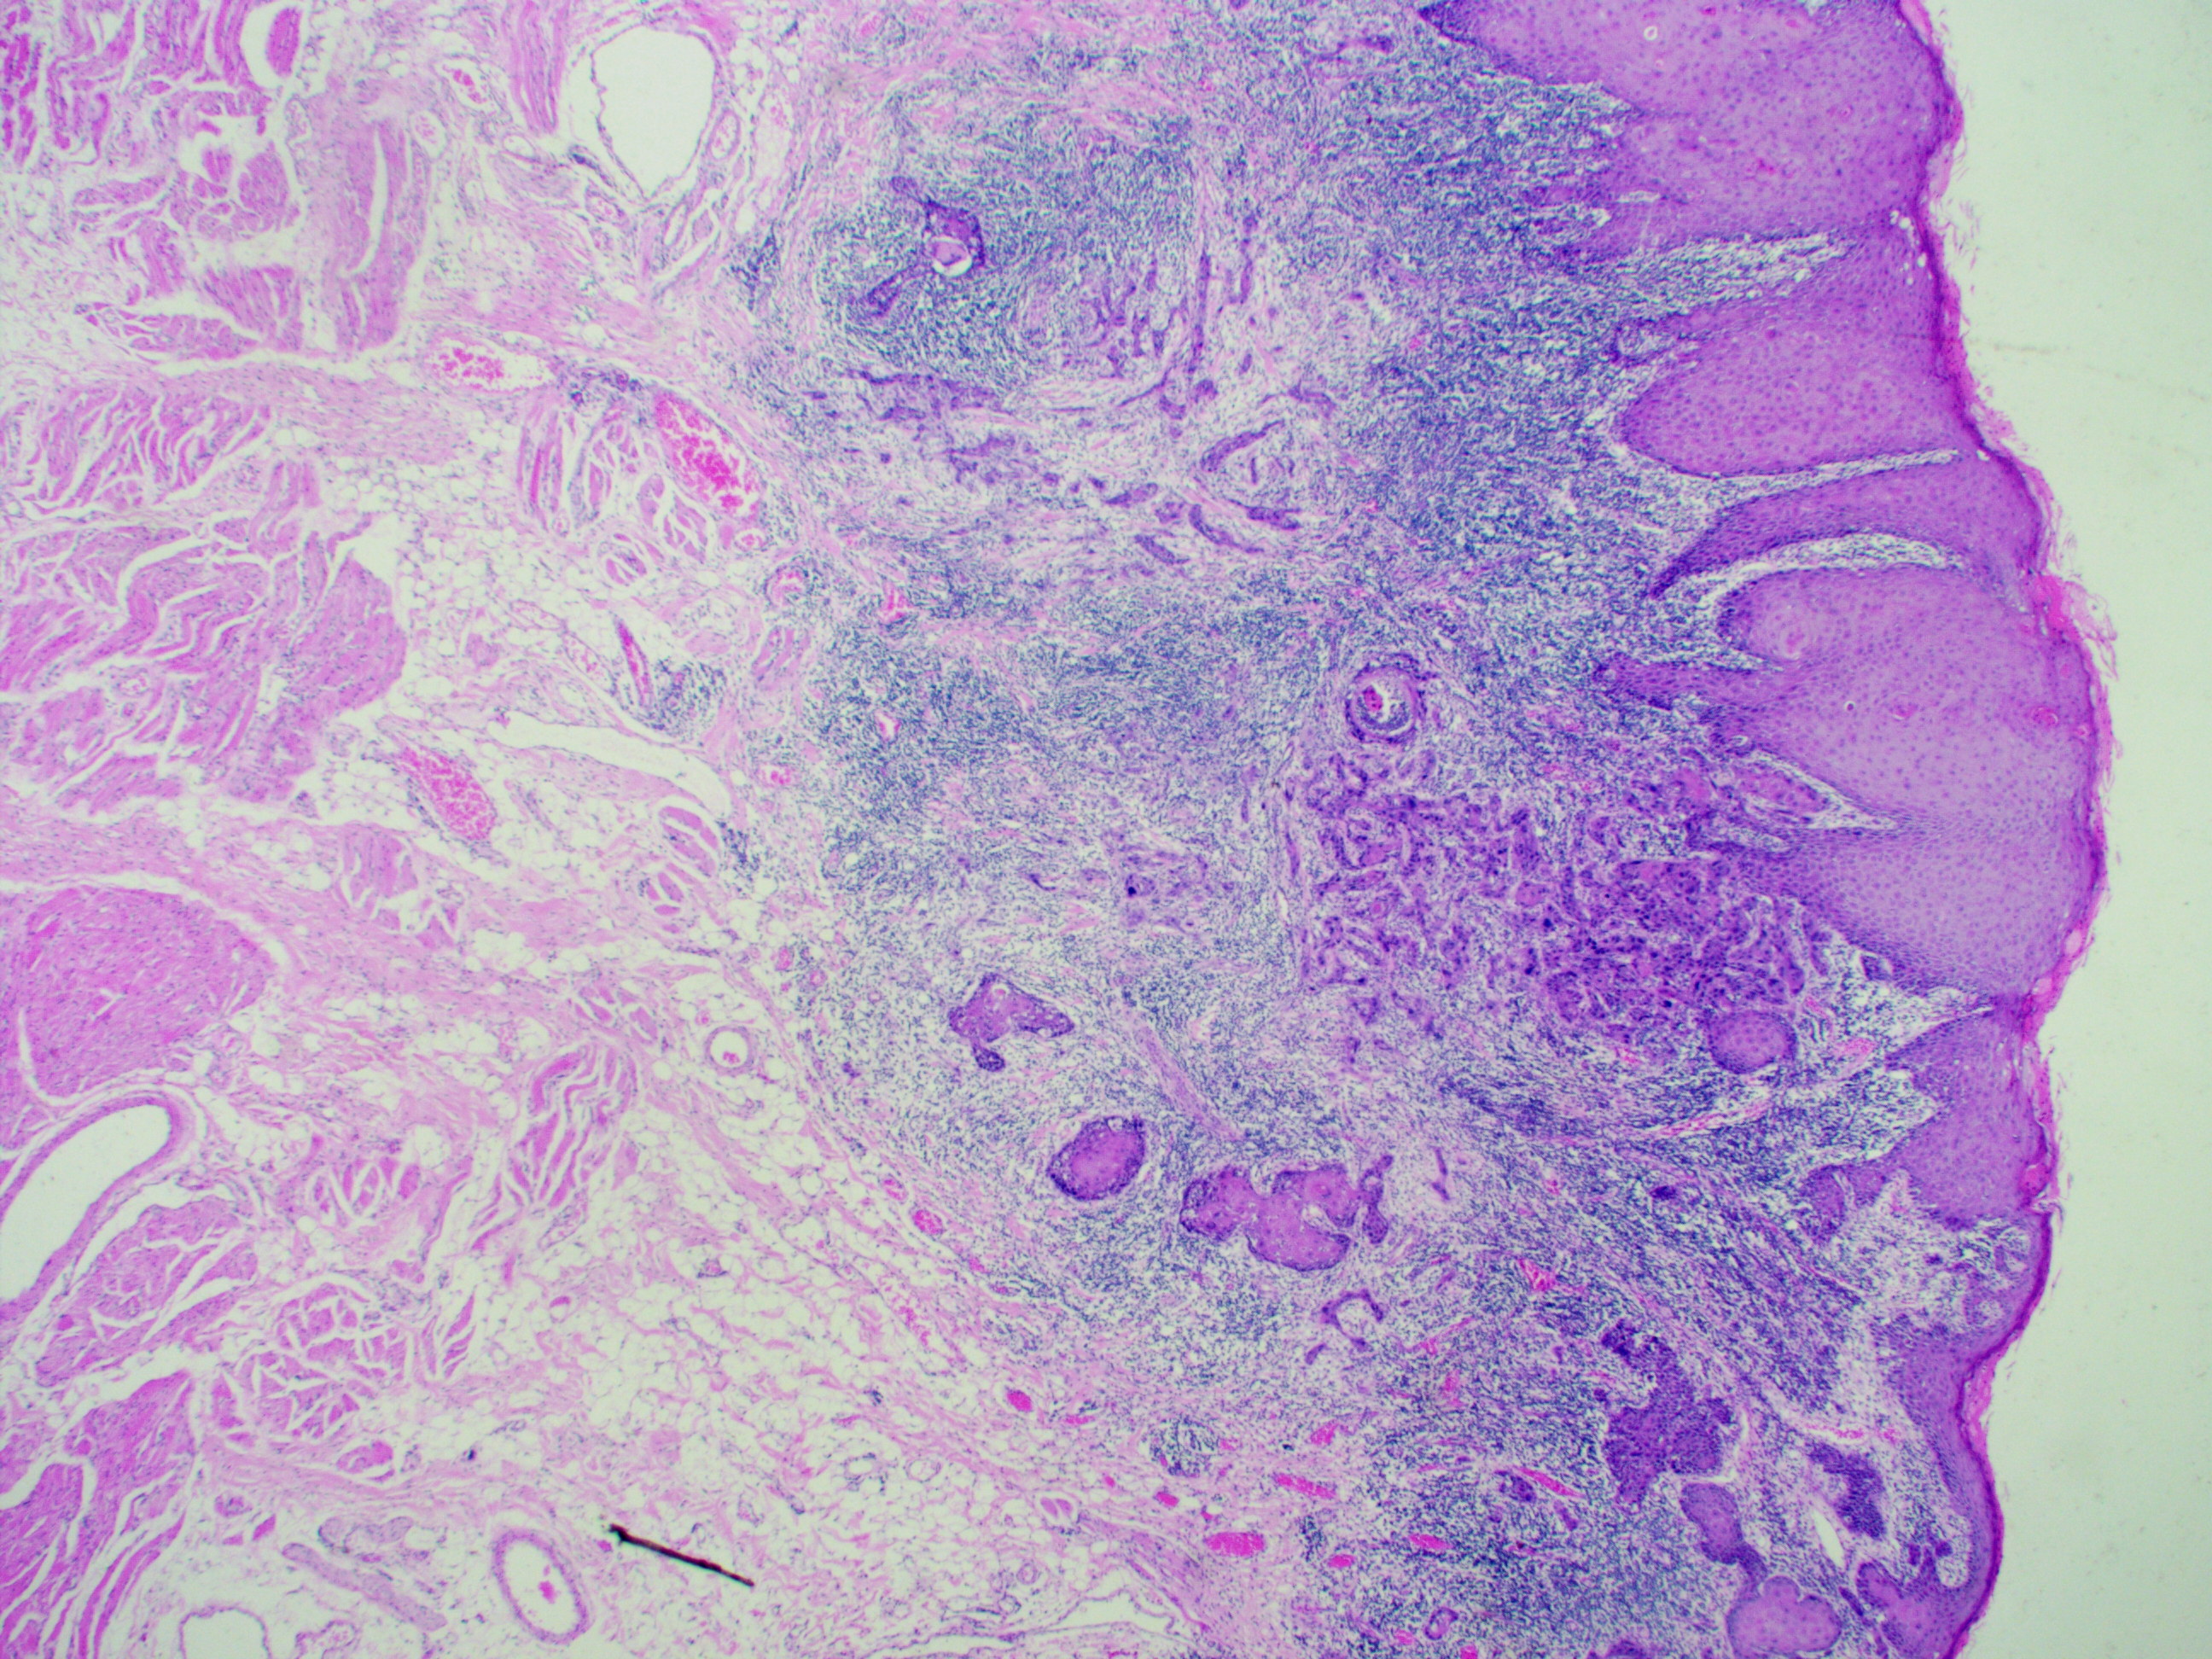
View 1: 2x objective.
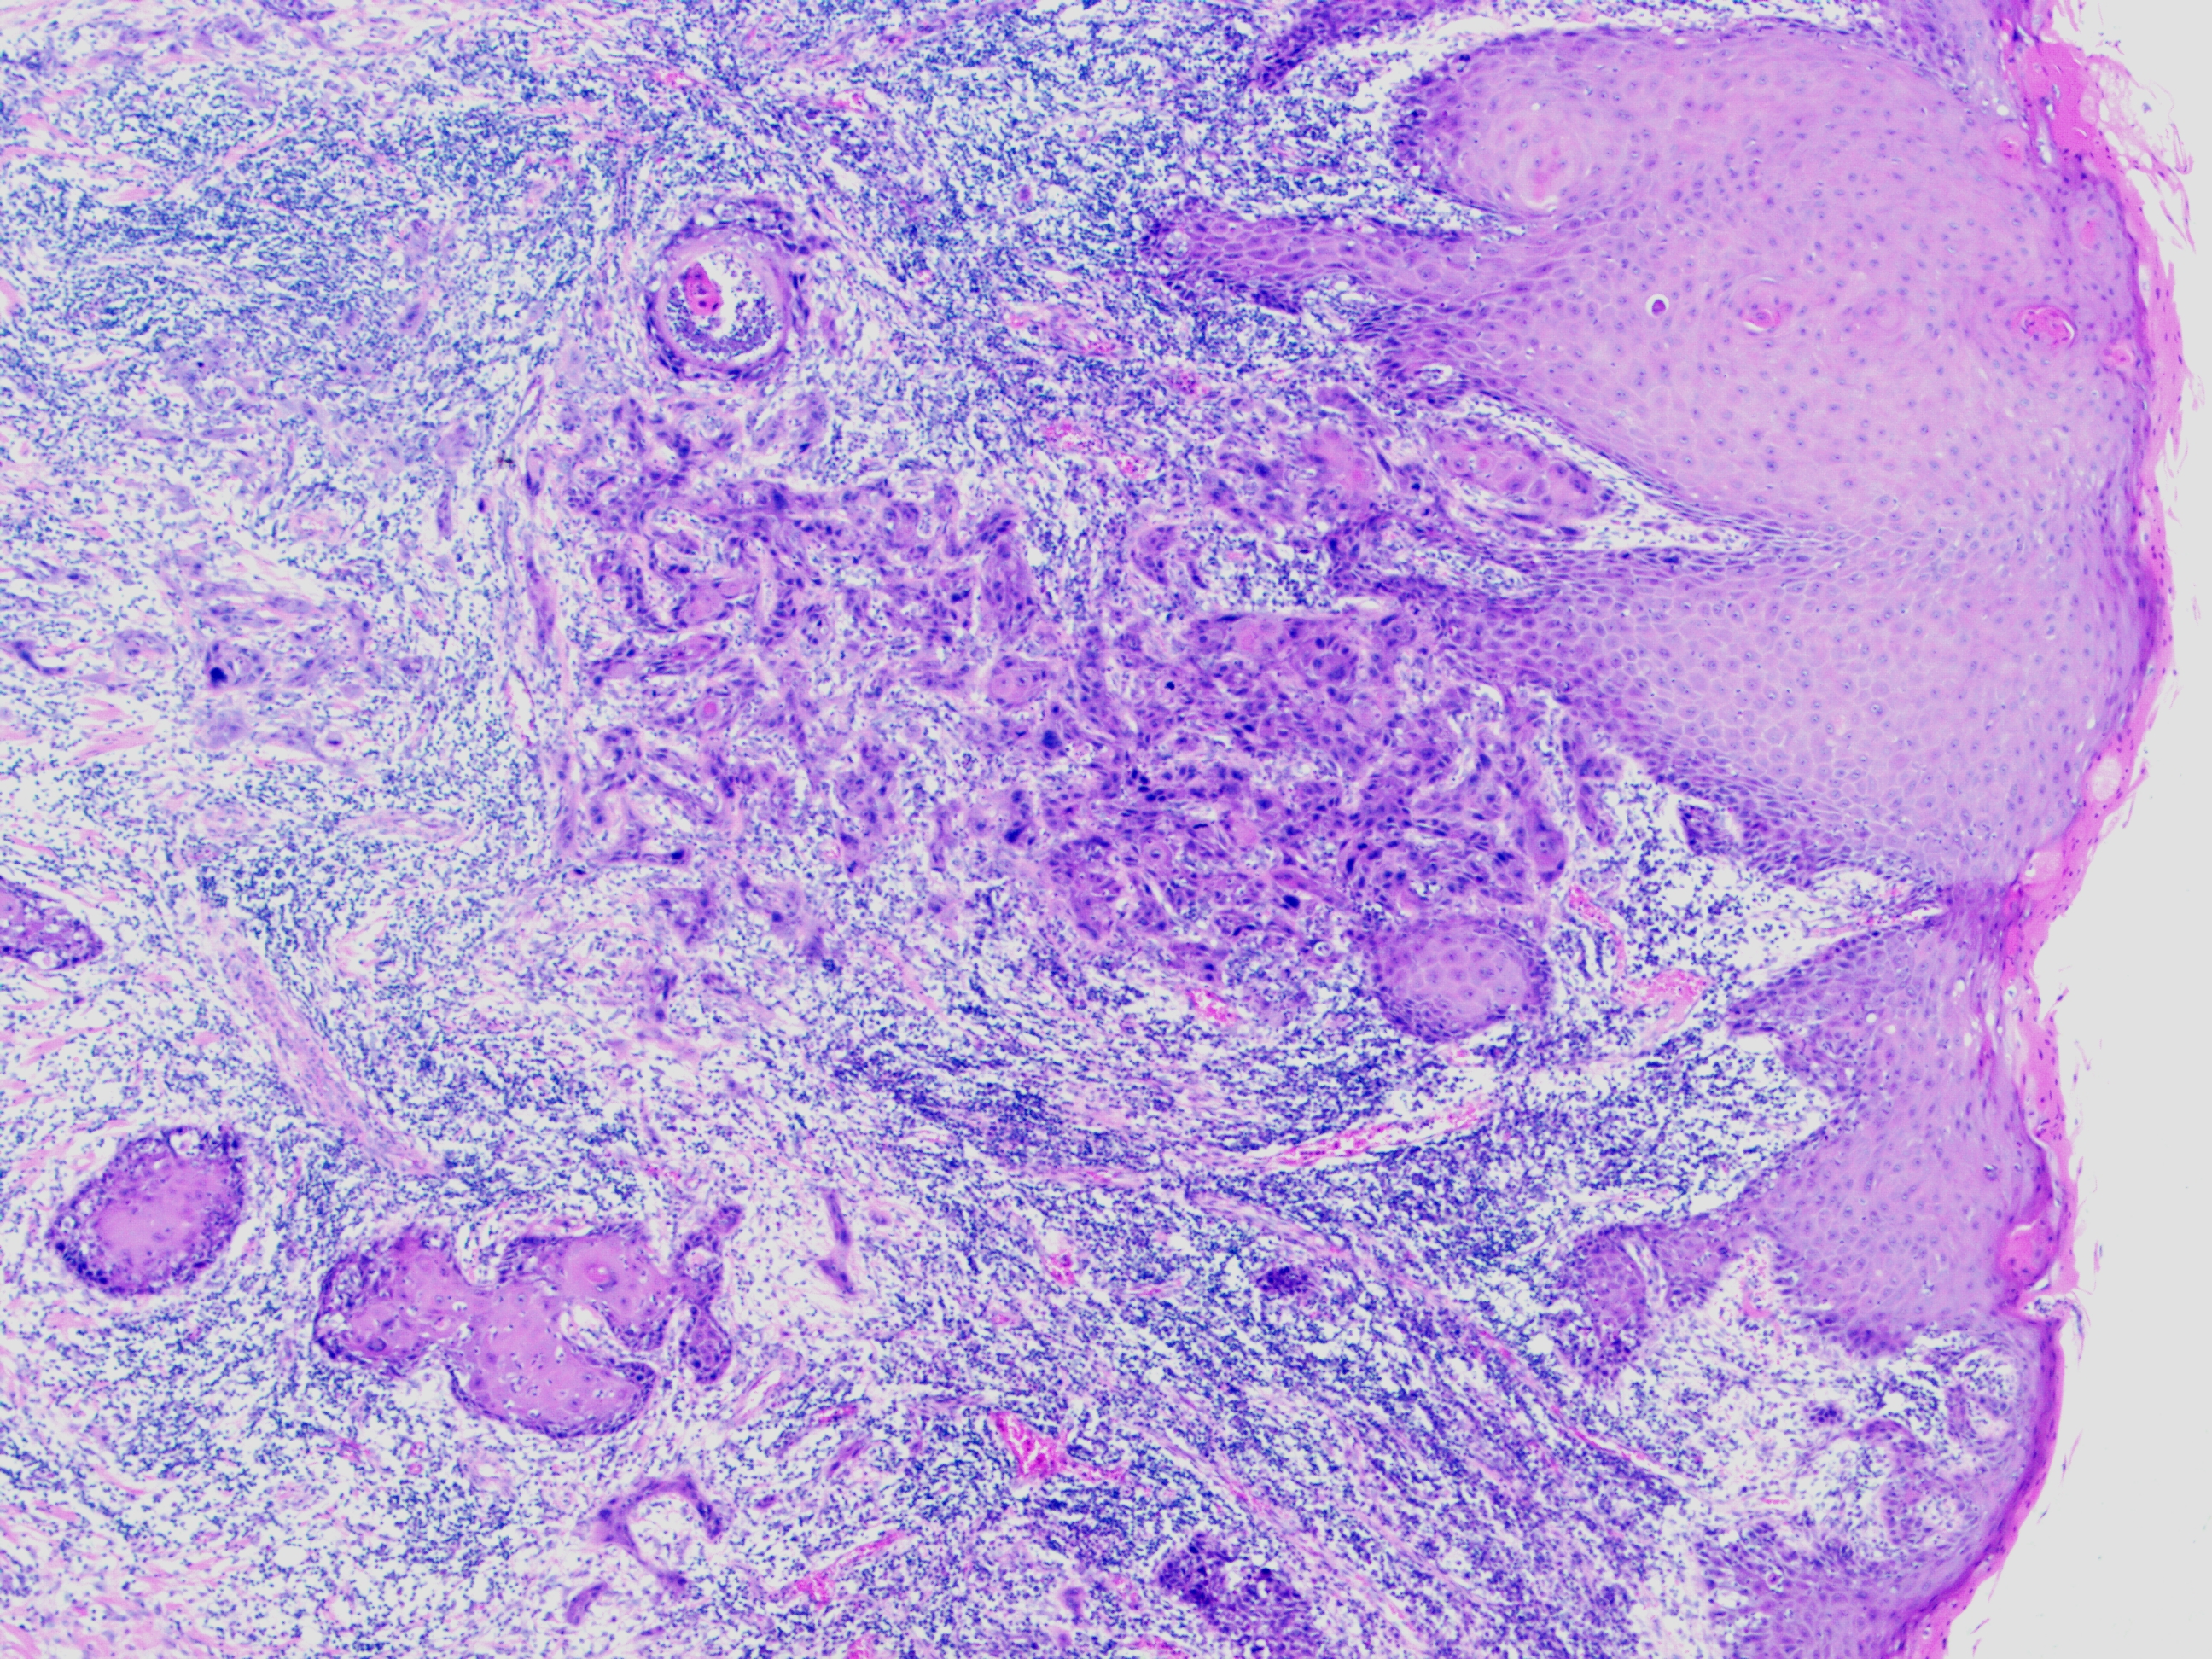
View 2: 4x objective.
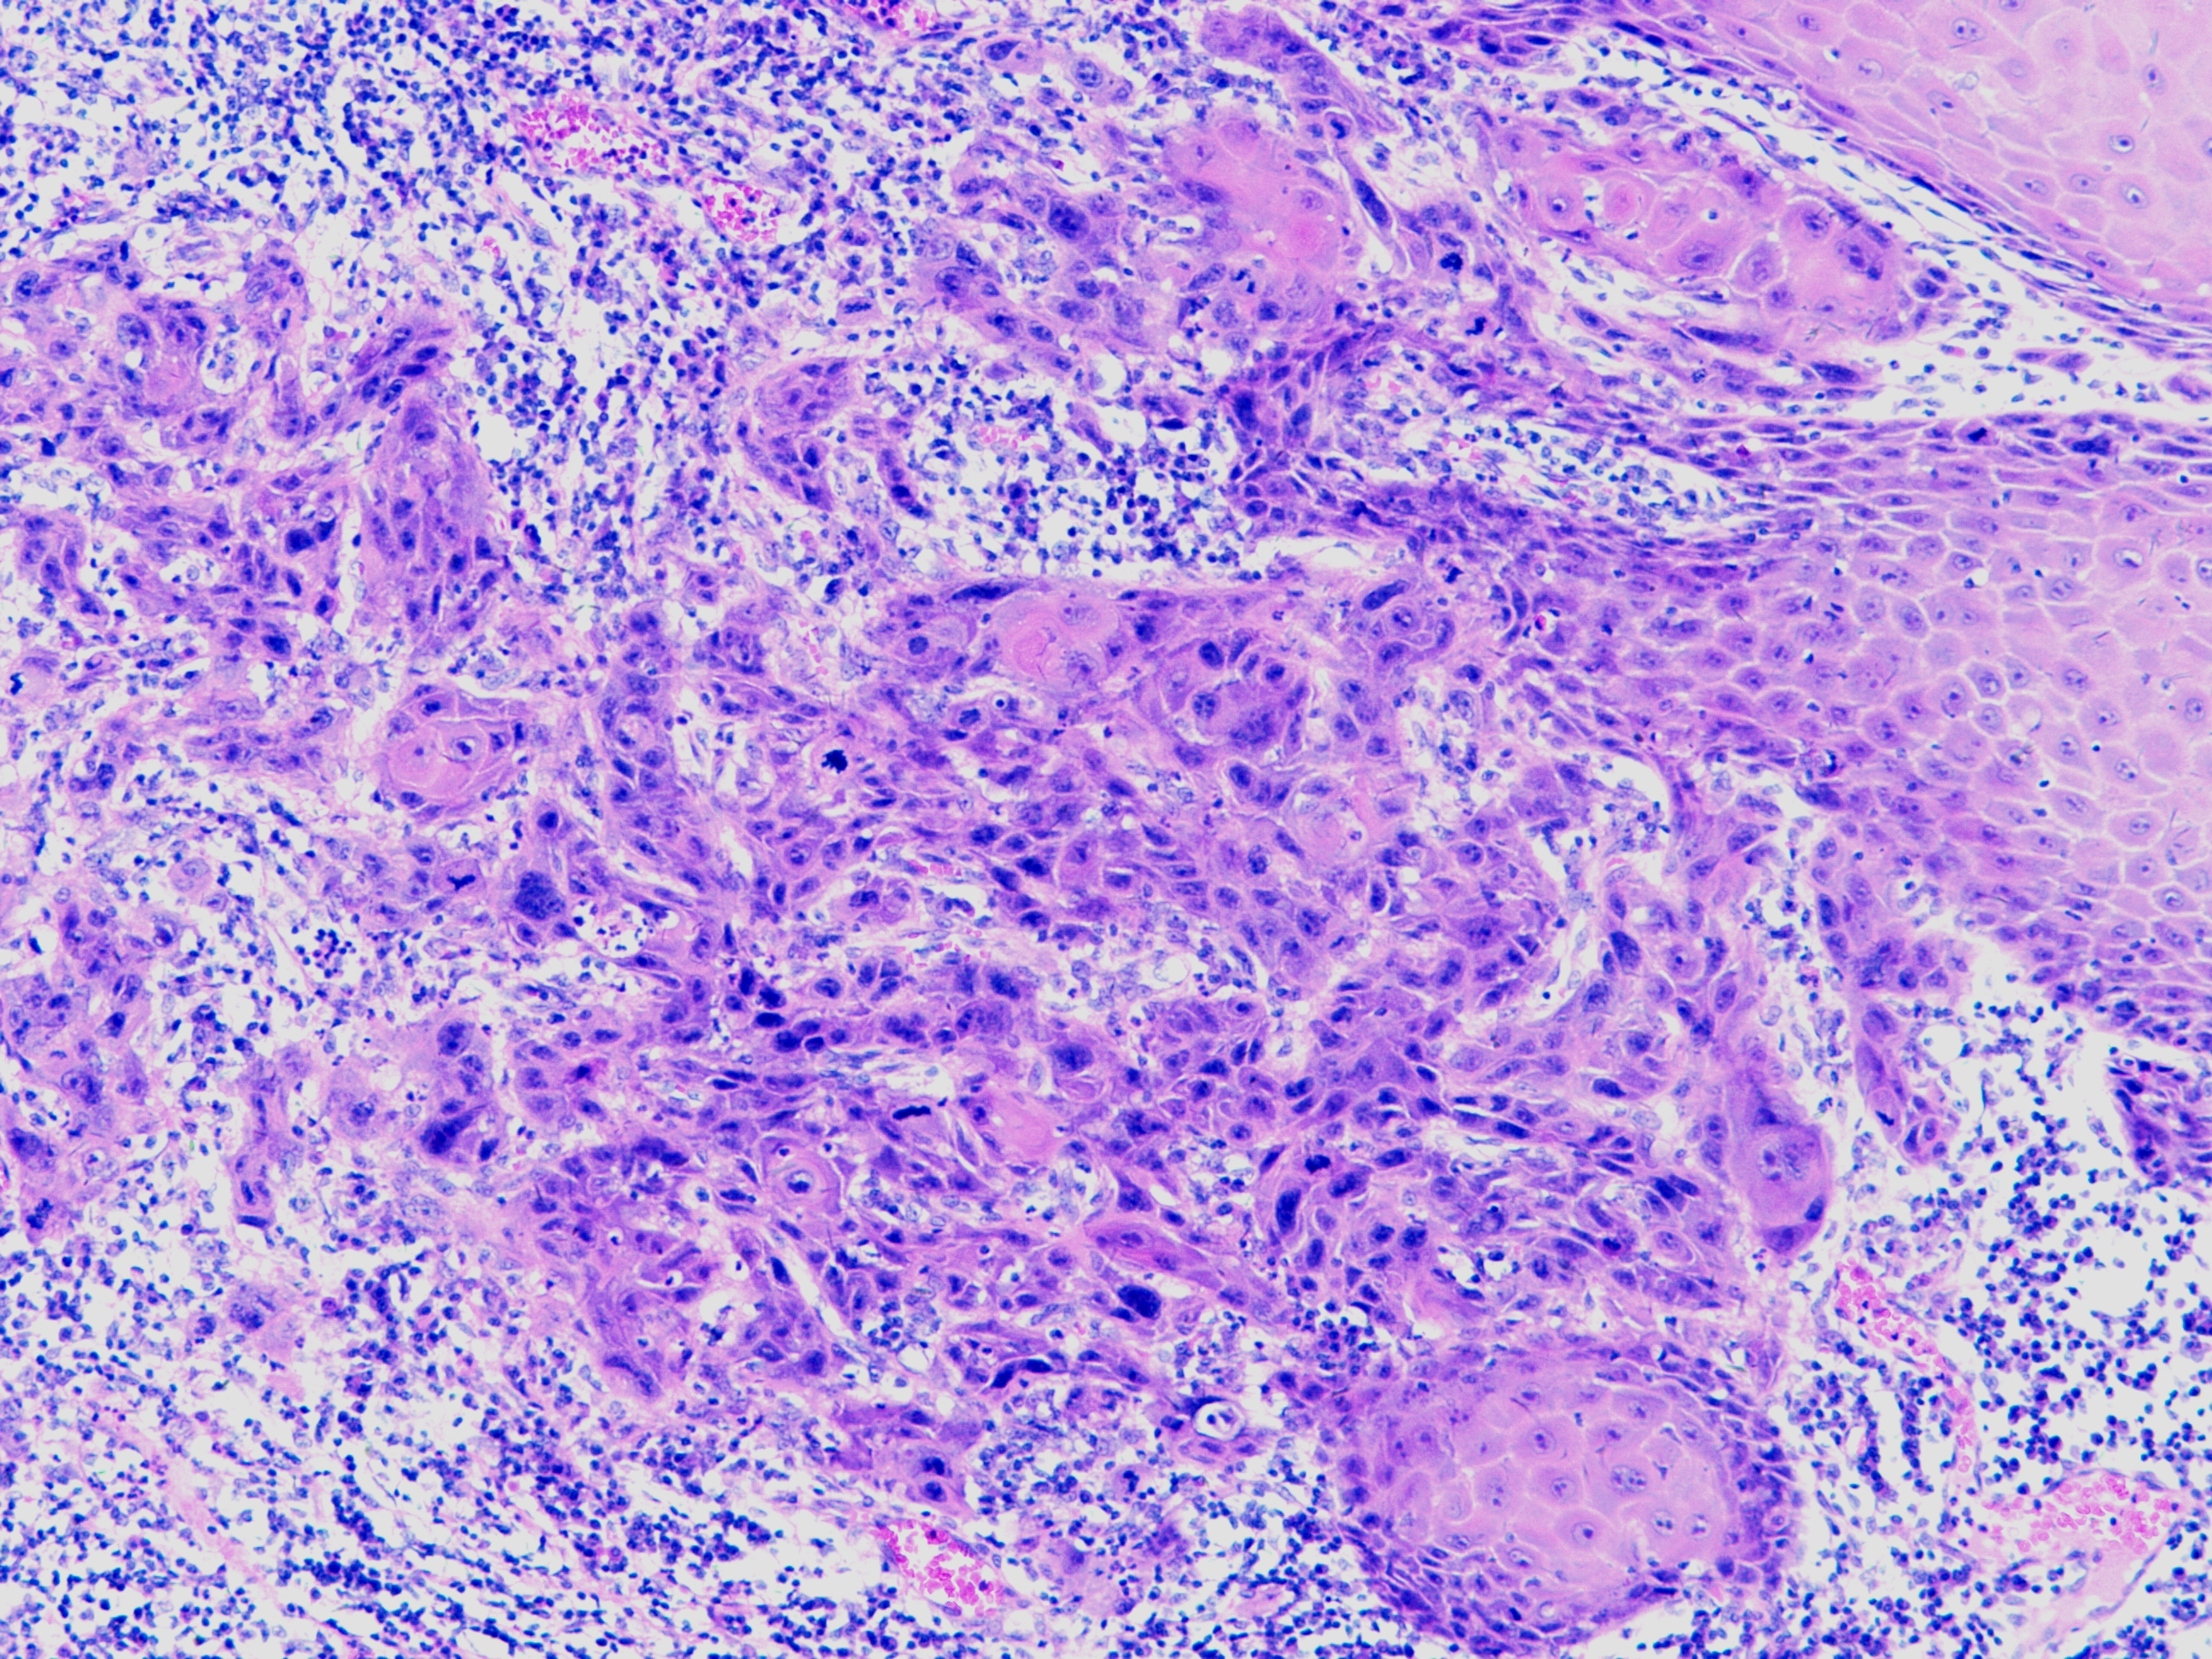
View 3: 10x objective.
H&E section from the inner cheek showing the lesion.
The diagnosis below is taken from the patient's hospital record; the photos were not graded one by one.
Pathology gave a diagnosis of oral squamous cell carcinoma, moderately differentiated.